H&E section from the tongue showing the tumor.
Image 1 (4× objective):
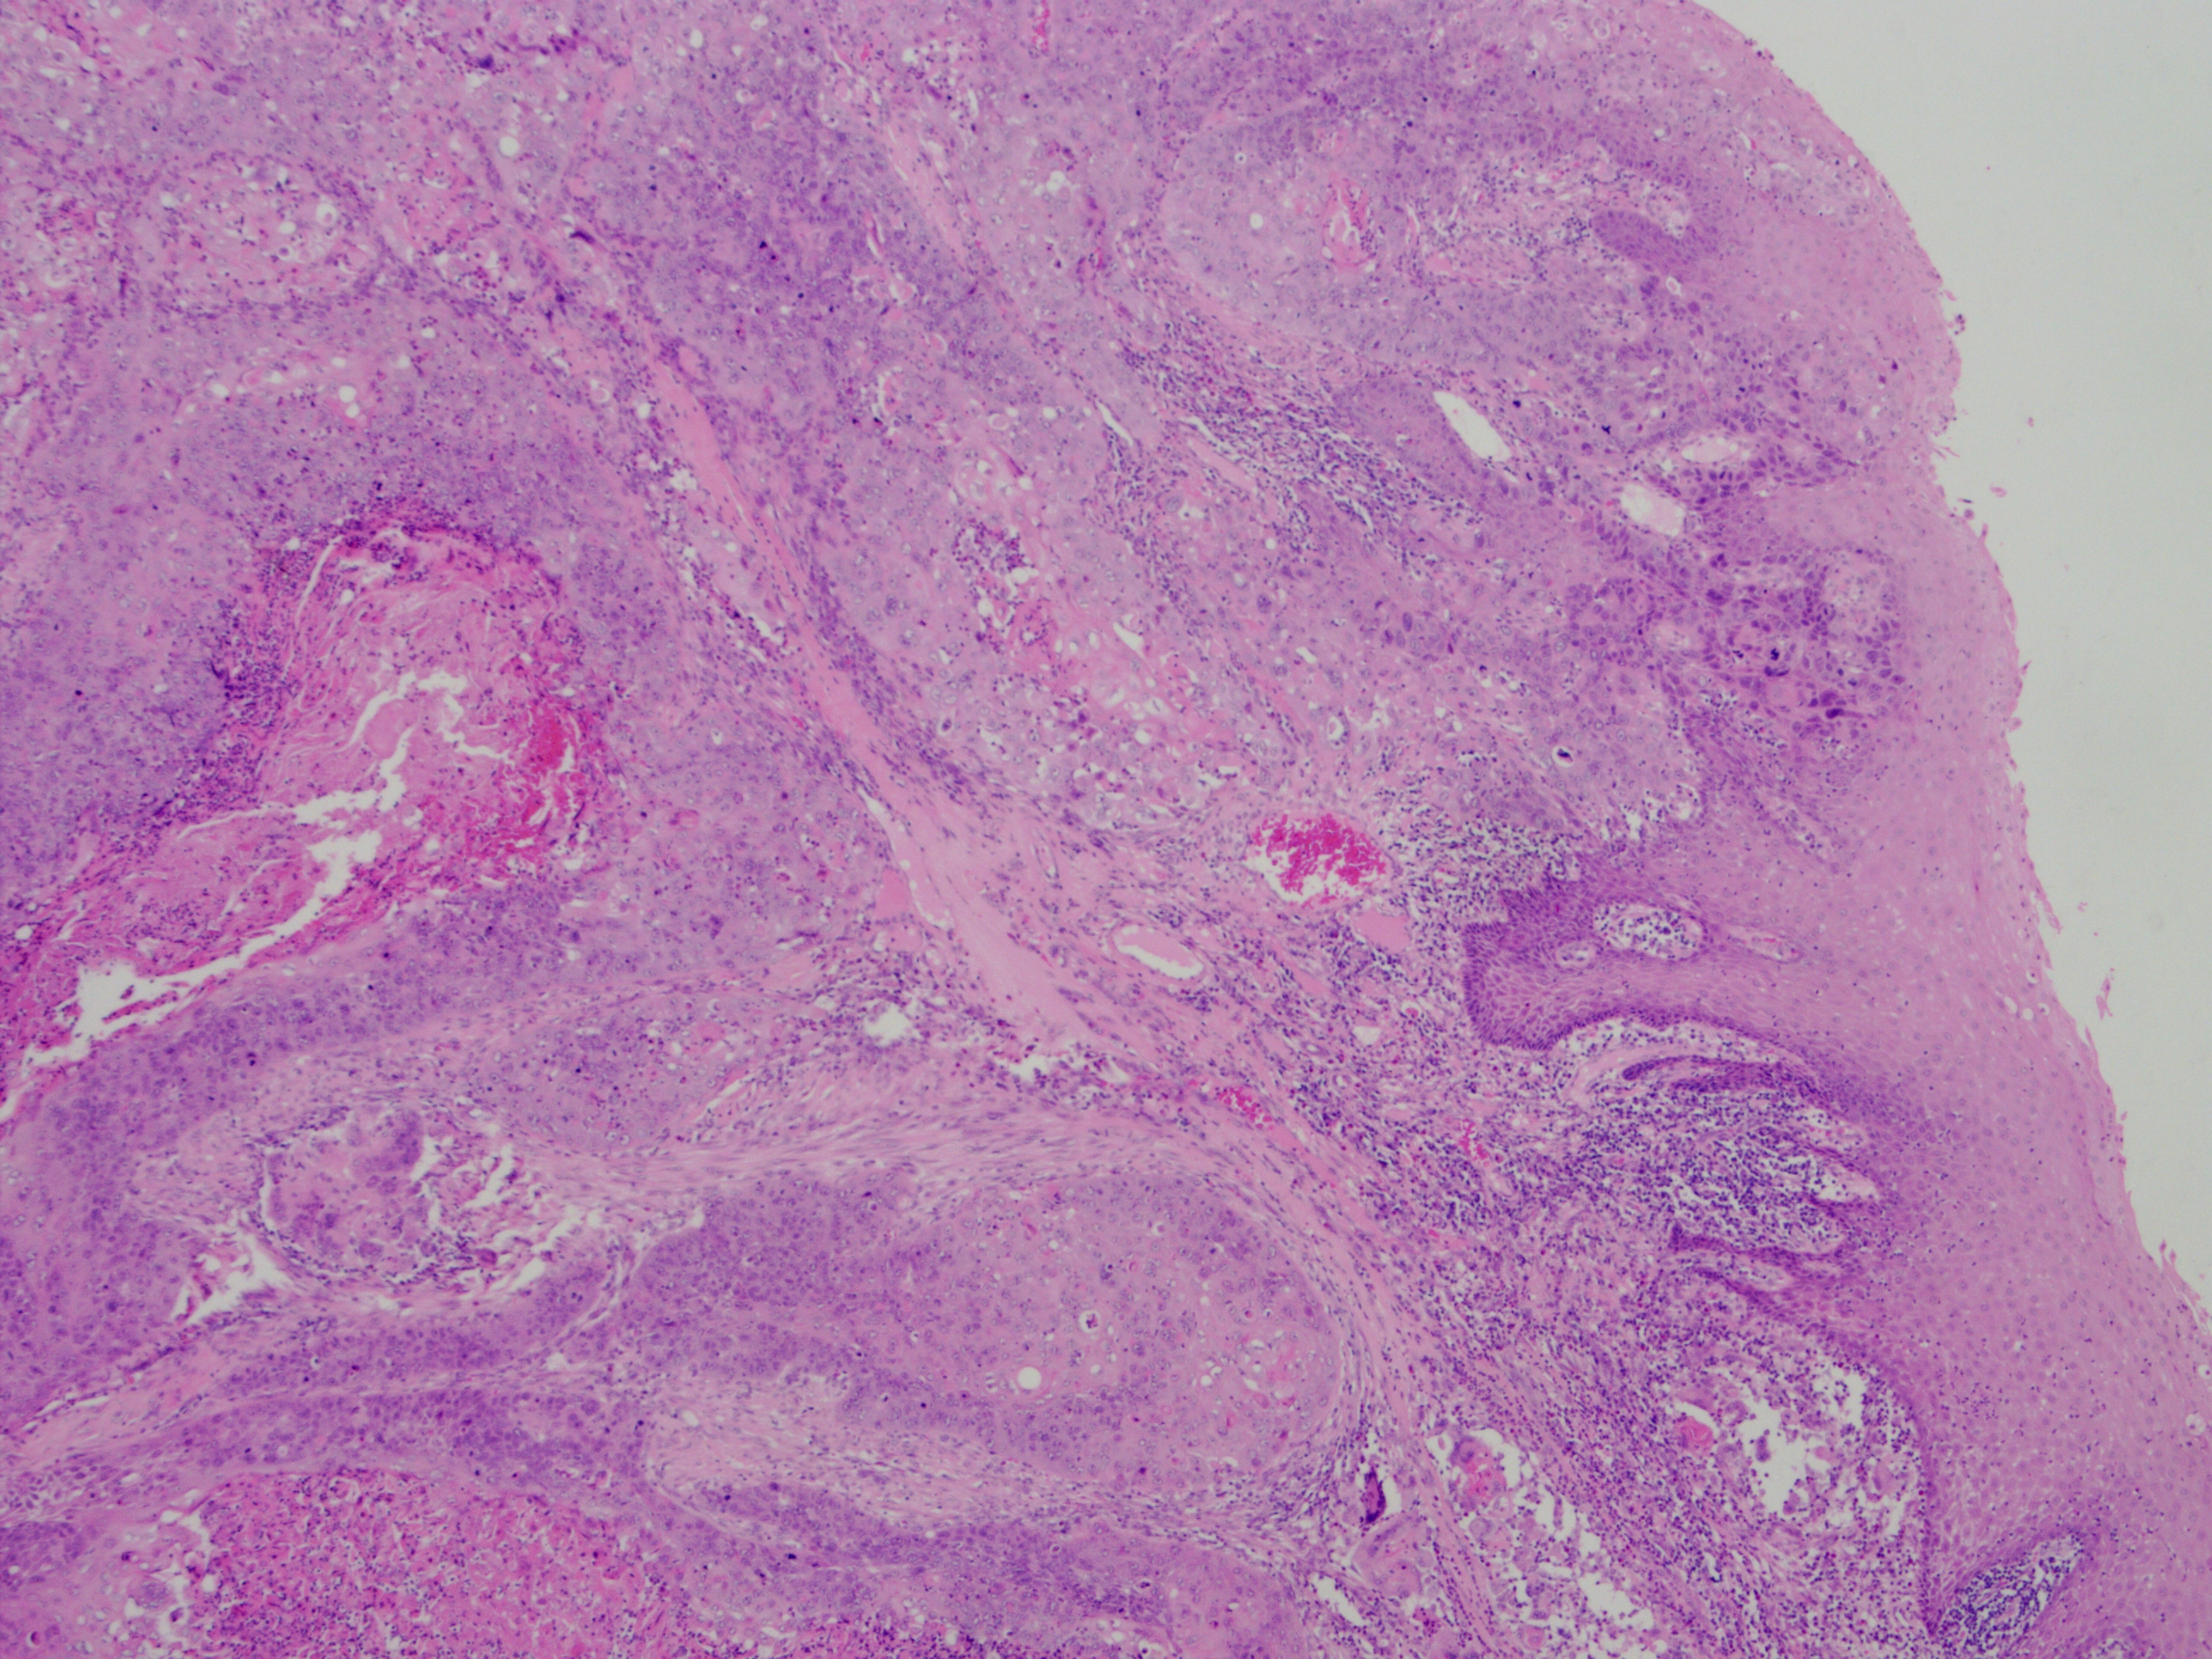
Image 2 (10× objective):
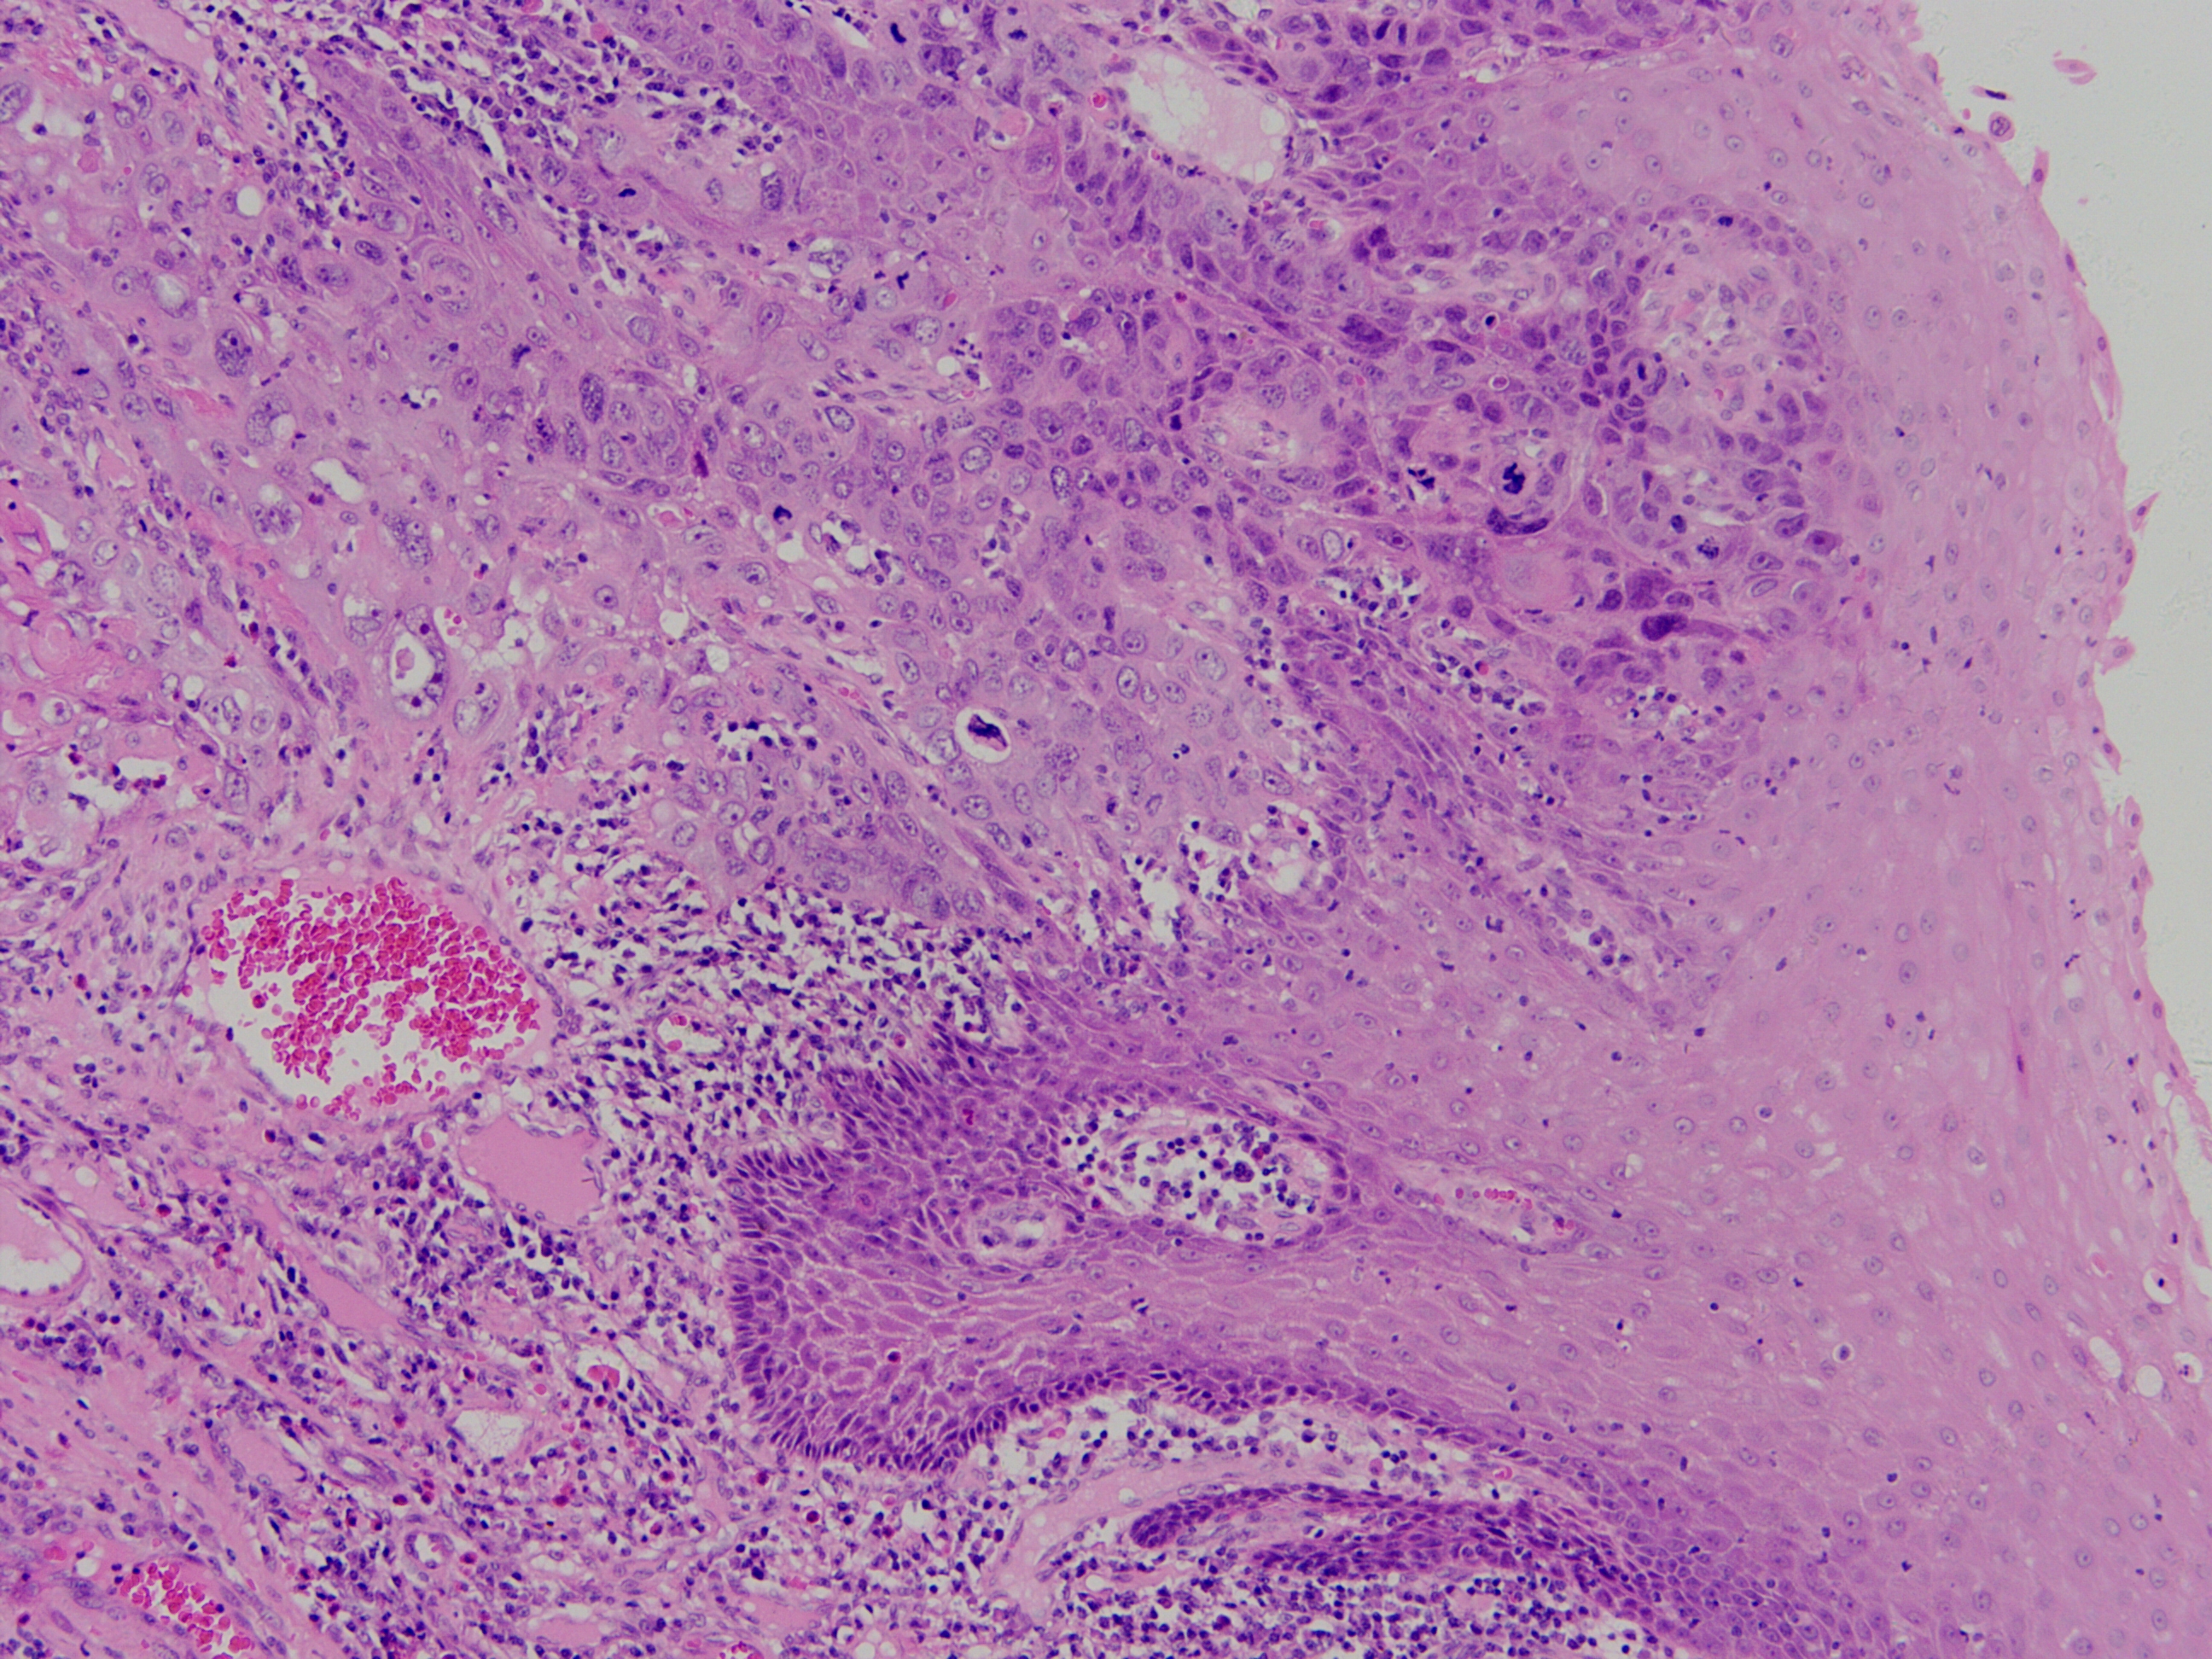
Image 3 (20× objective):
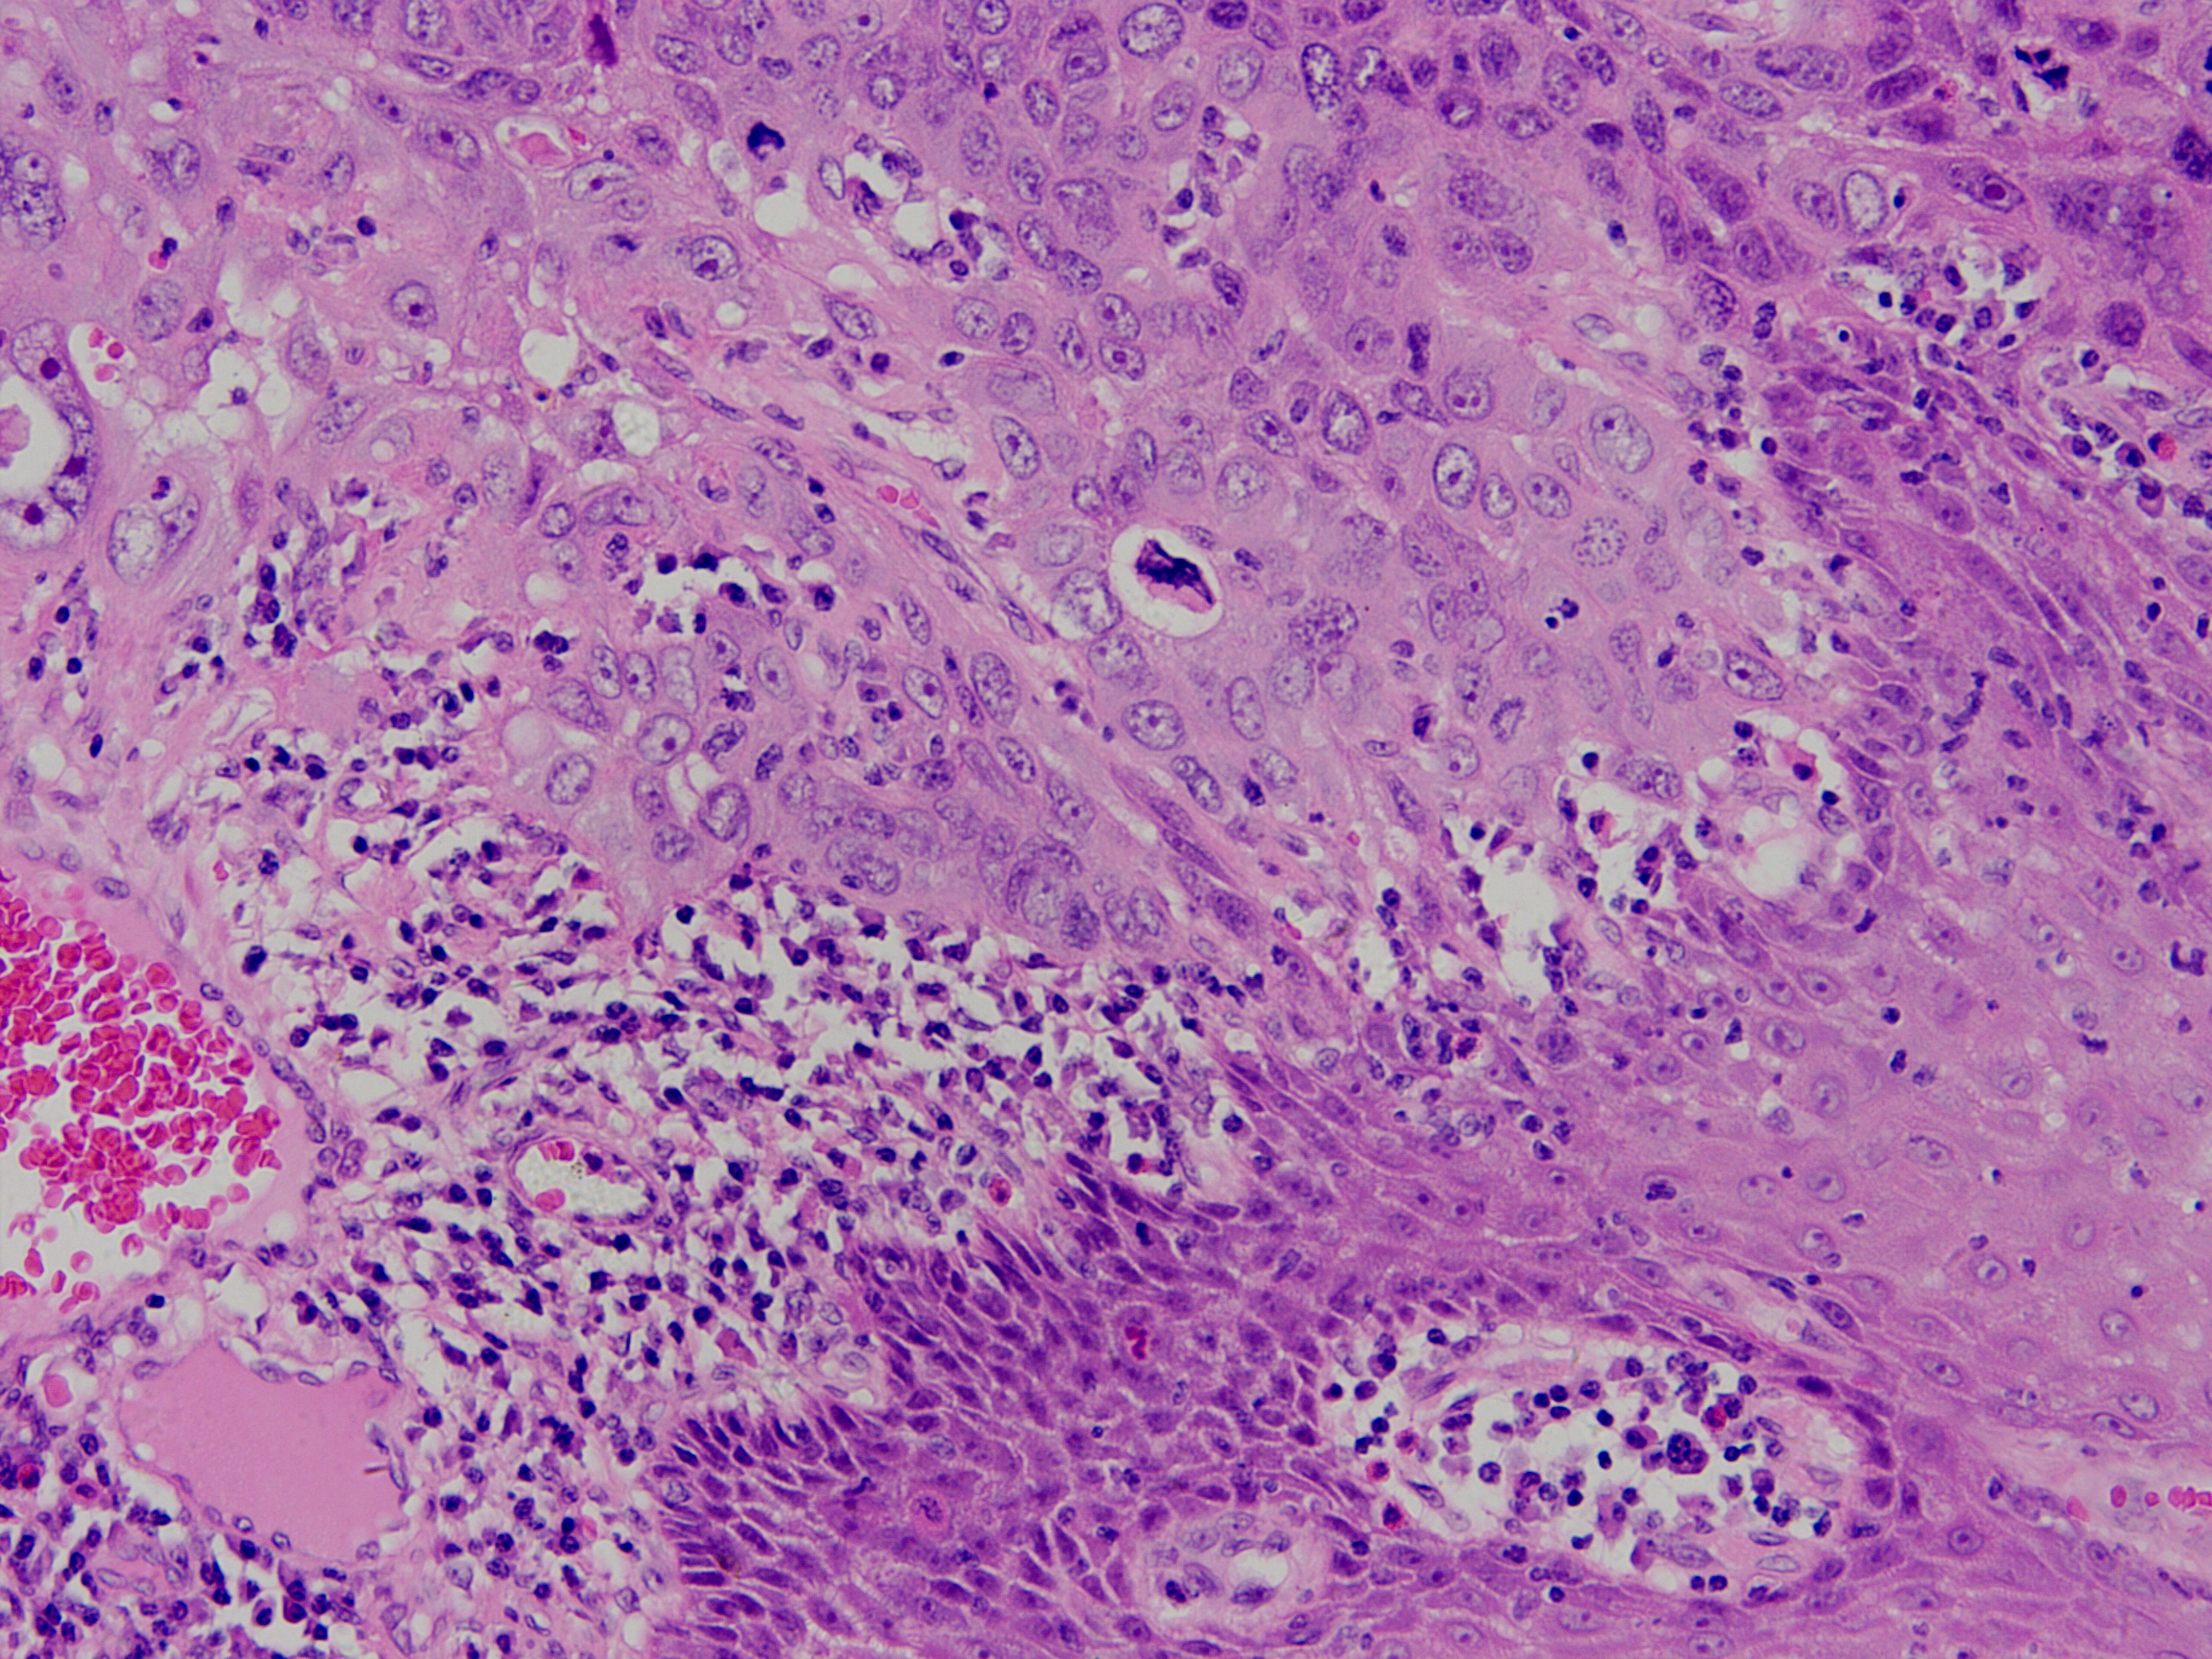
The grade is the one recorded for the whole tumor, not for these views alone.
{
  "diagnosis": "squamous cell carcinoma",
  "differentiation": "moderately differentiated"
}